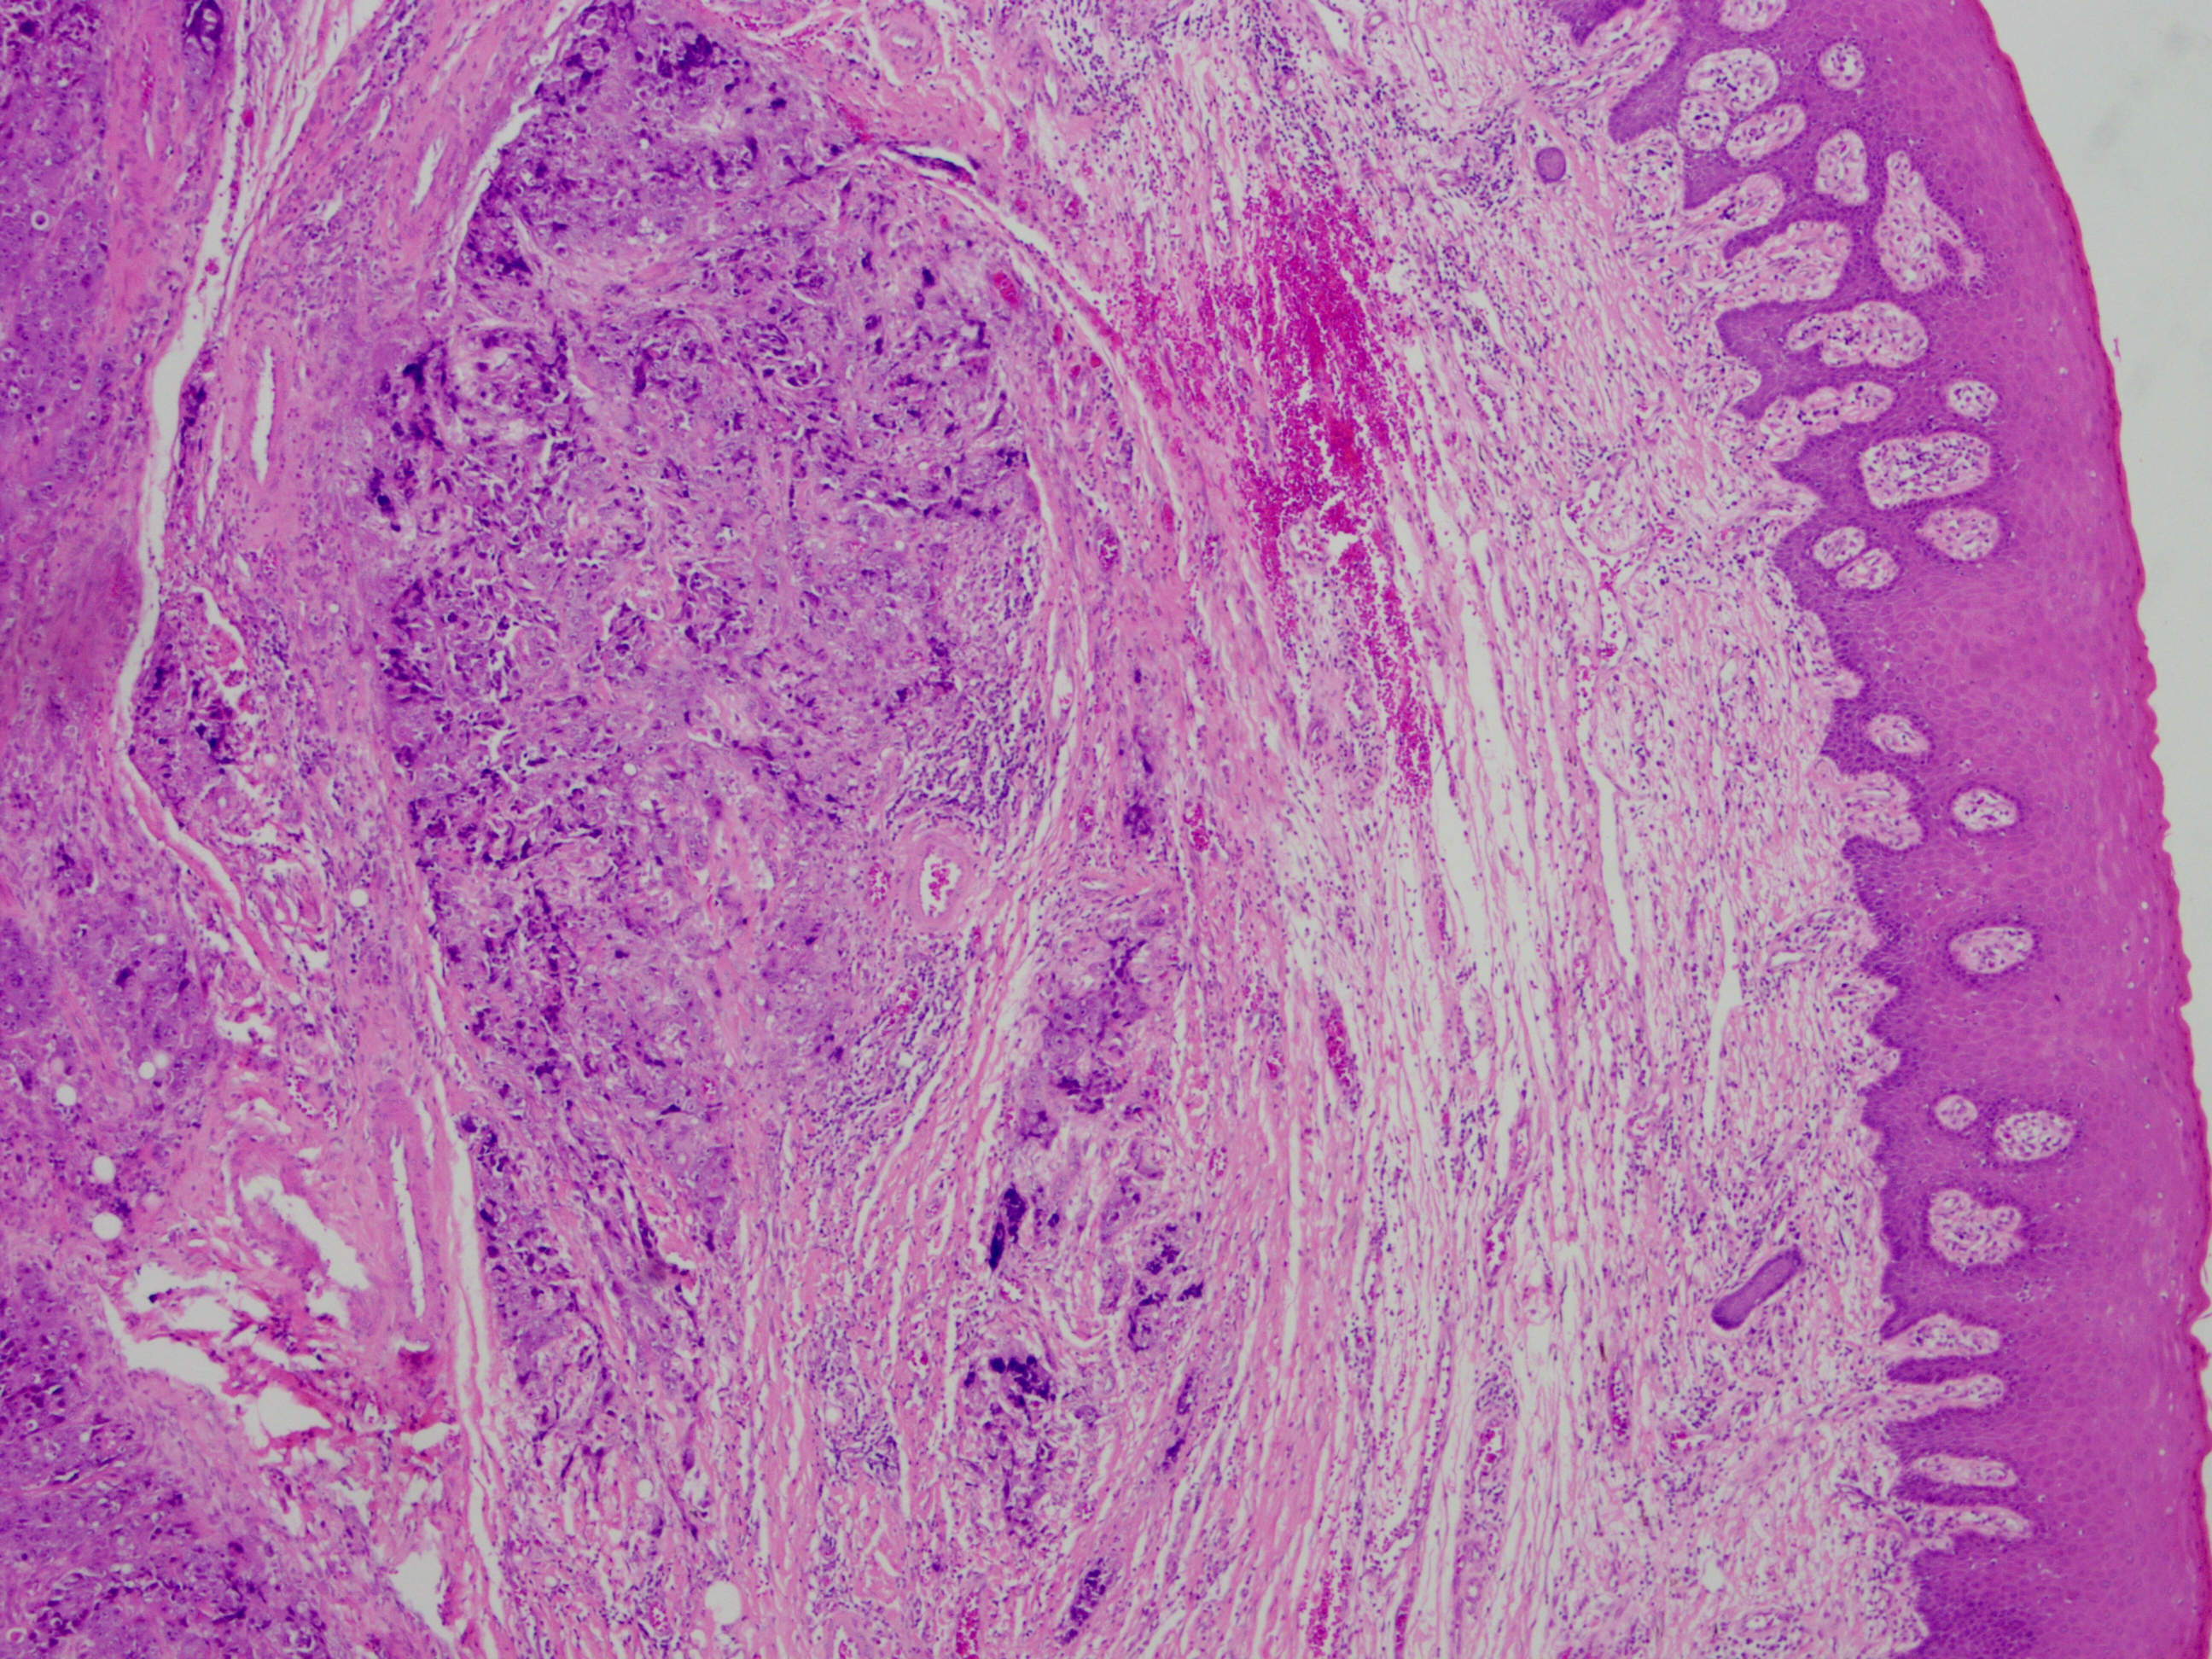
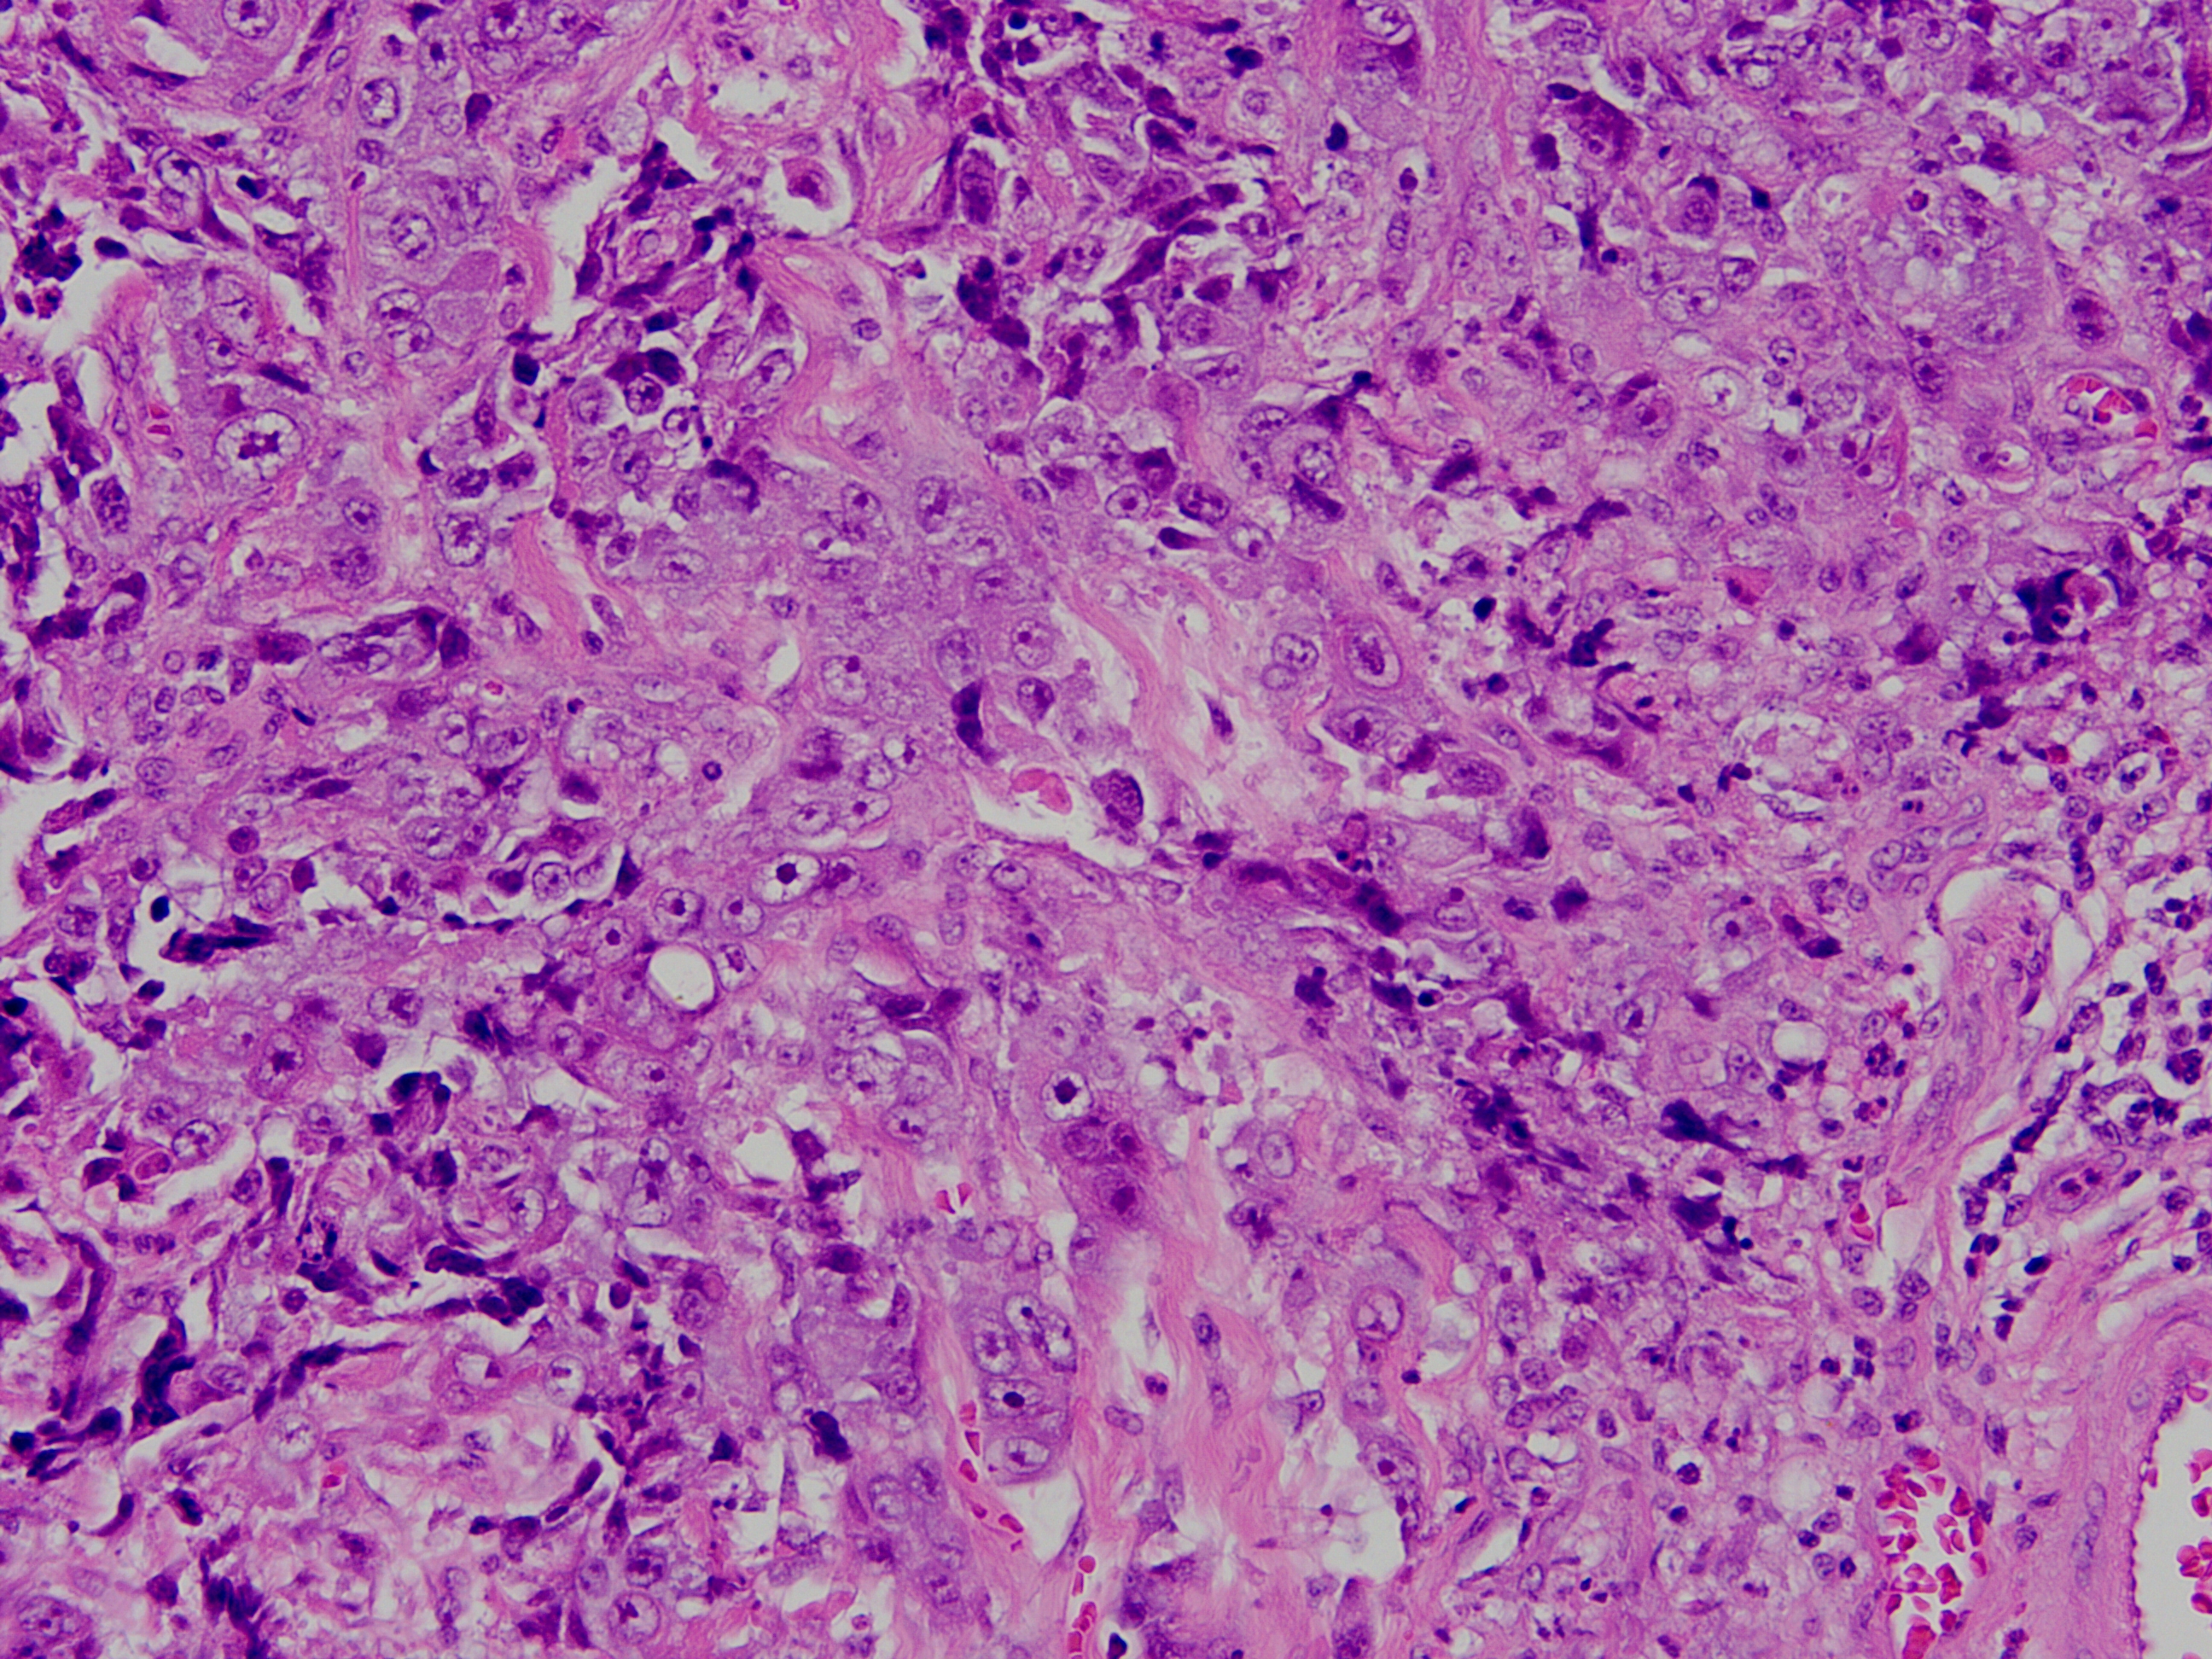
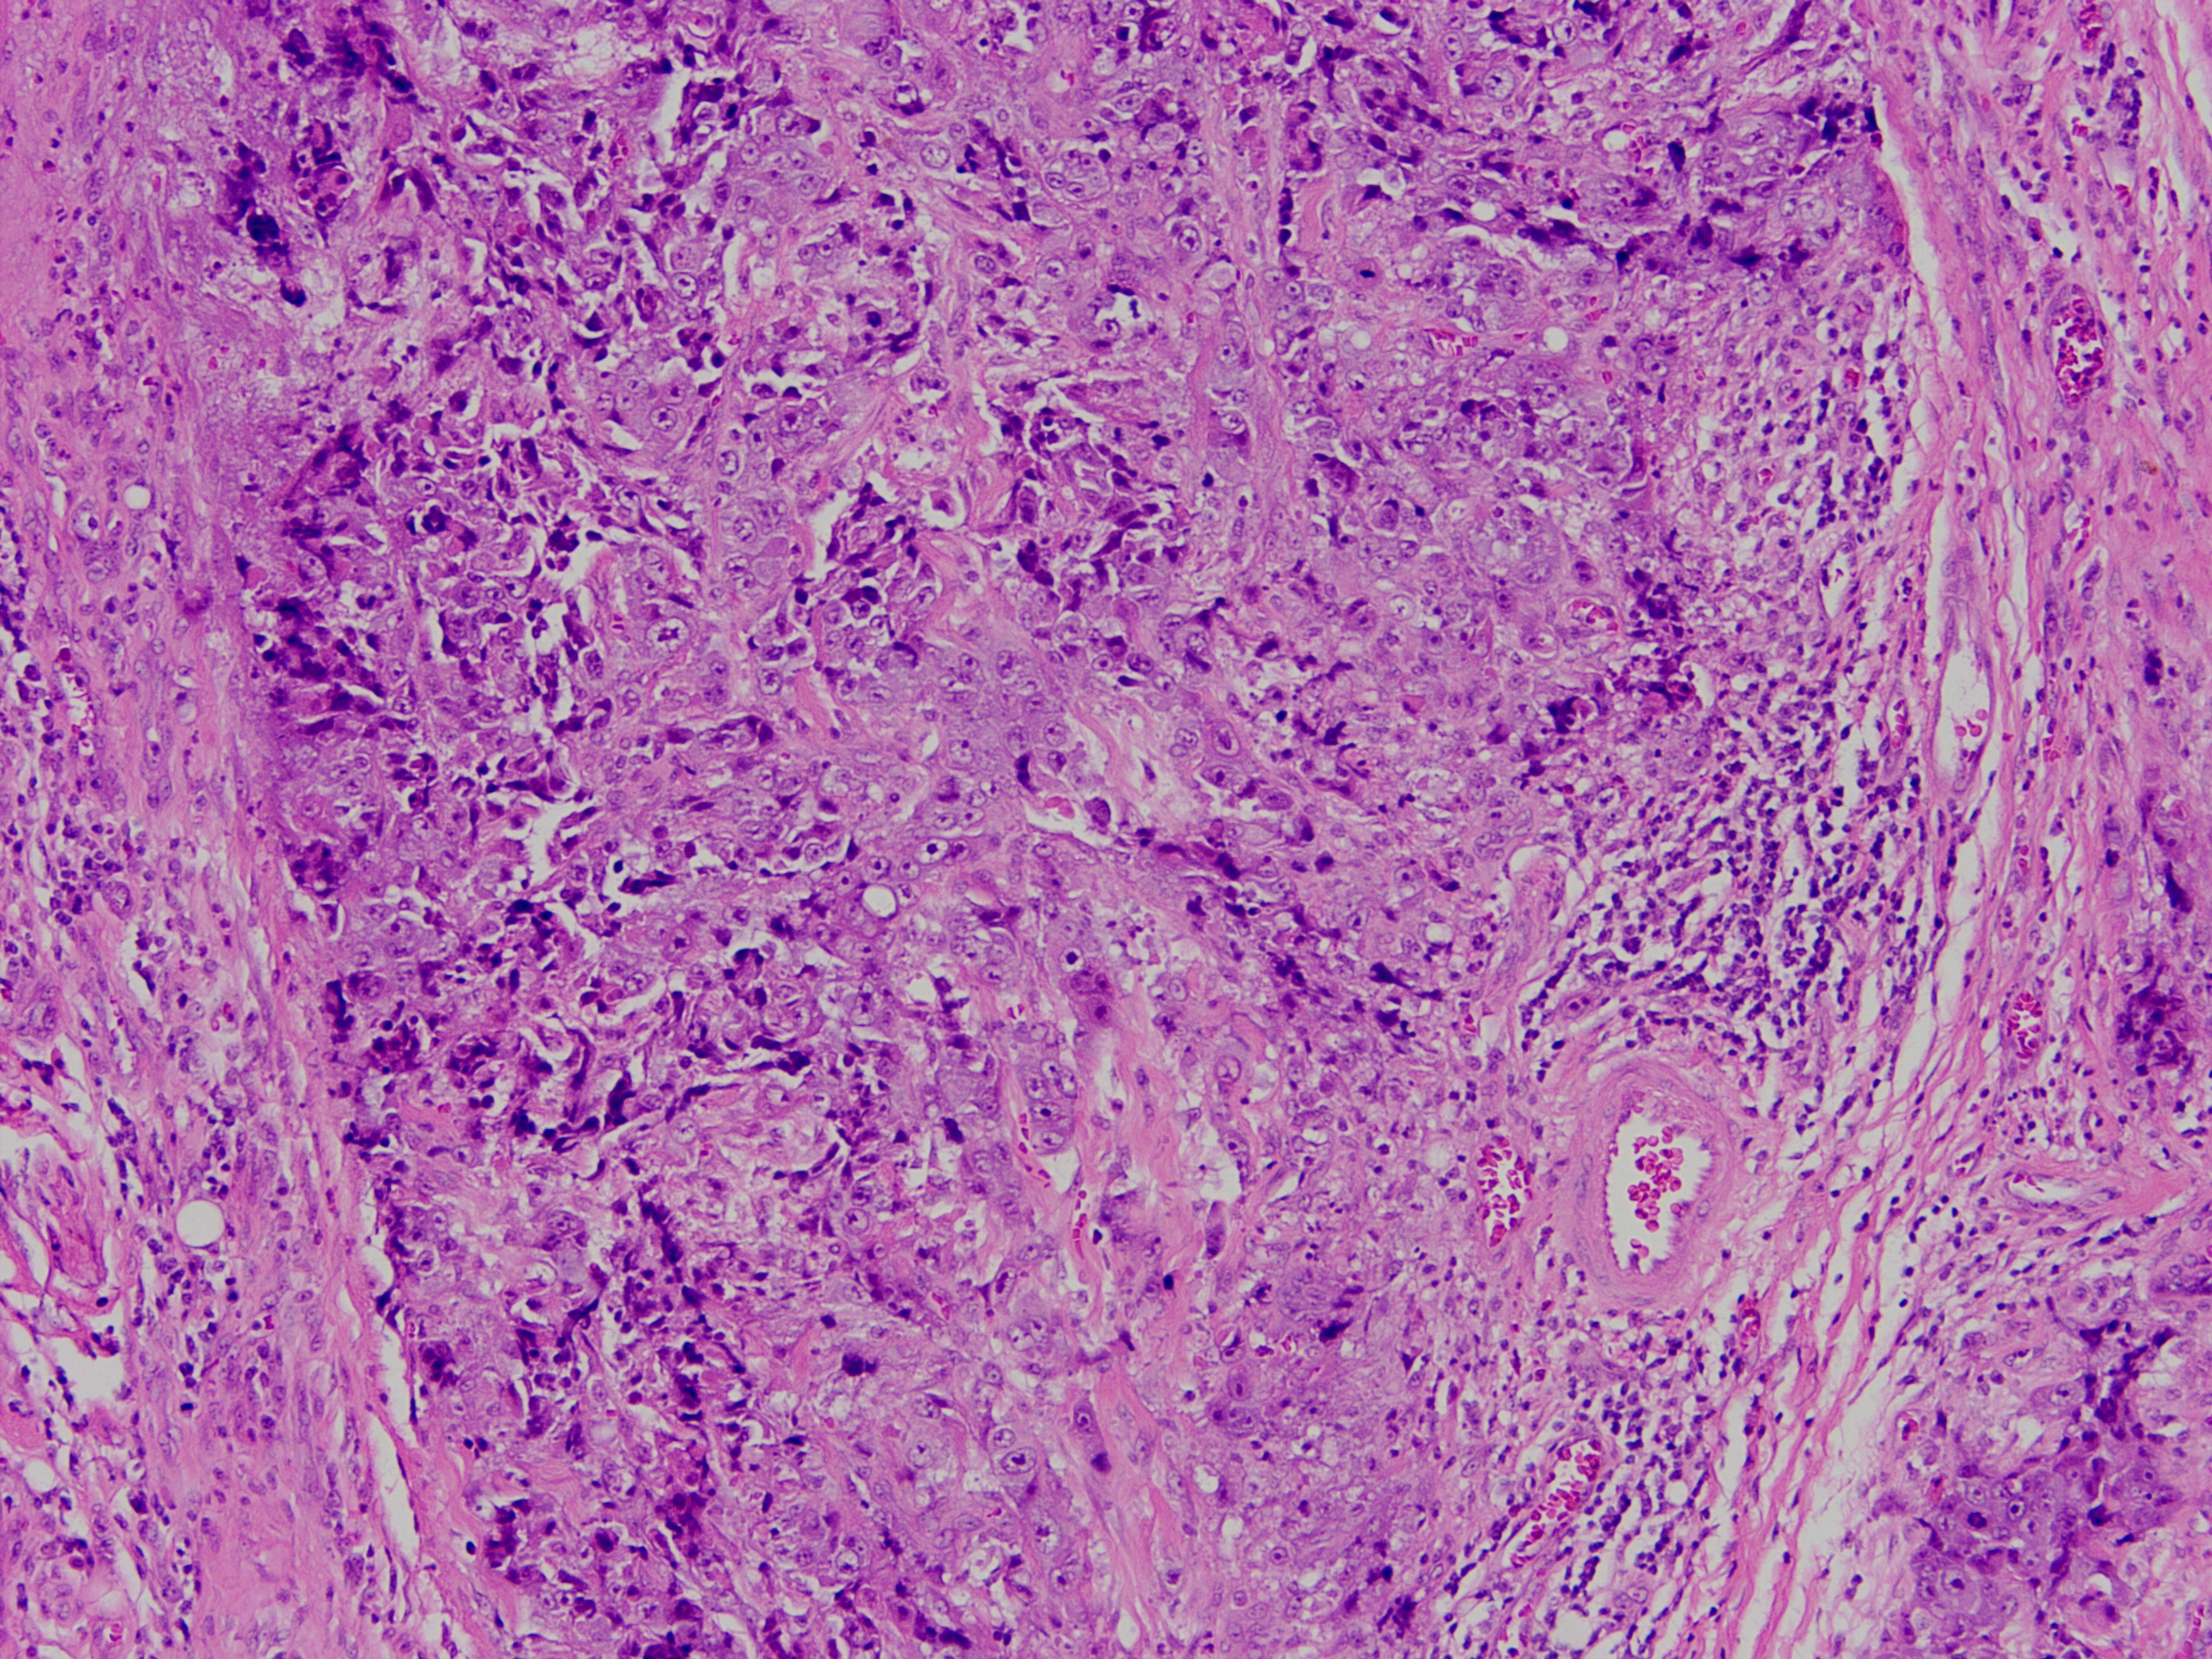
Hematoxylin and eosin section from the gingiva or jaw, with the lesion photographed through the microscope with objectives of 4×, 20× and 10×, in that order.
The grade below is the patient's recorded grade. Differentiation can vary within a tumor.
Diagnosis: oral squamous cell carcinoma
Differentiation: poorly differentiated